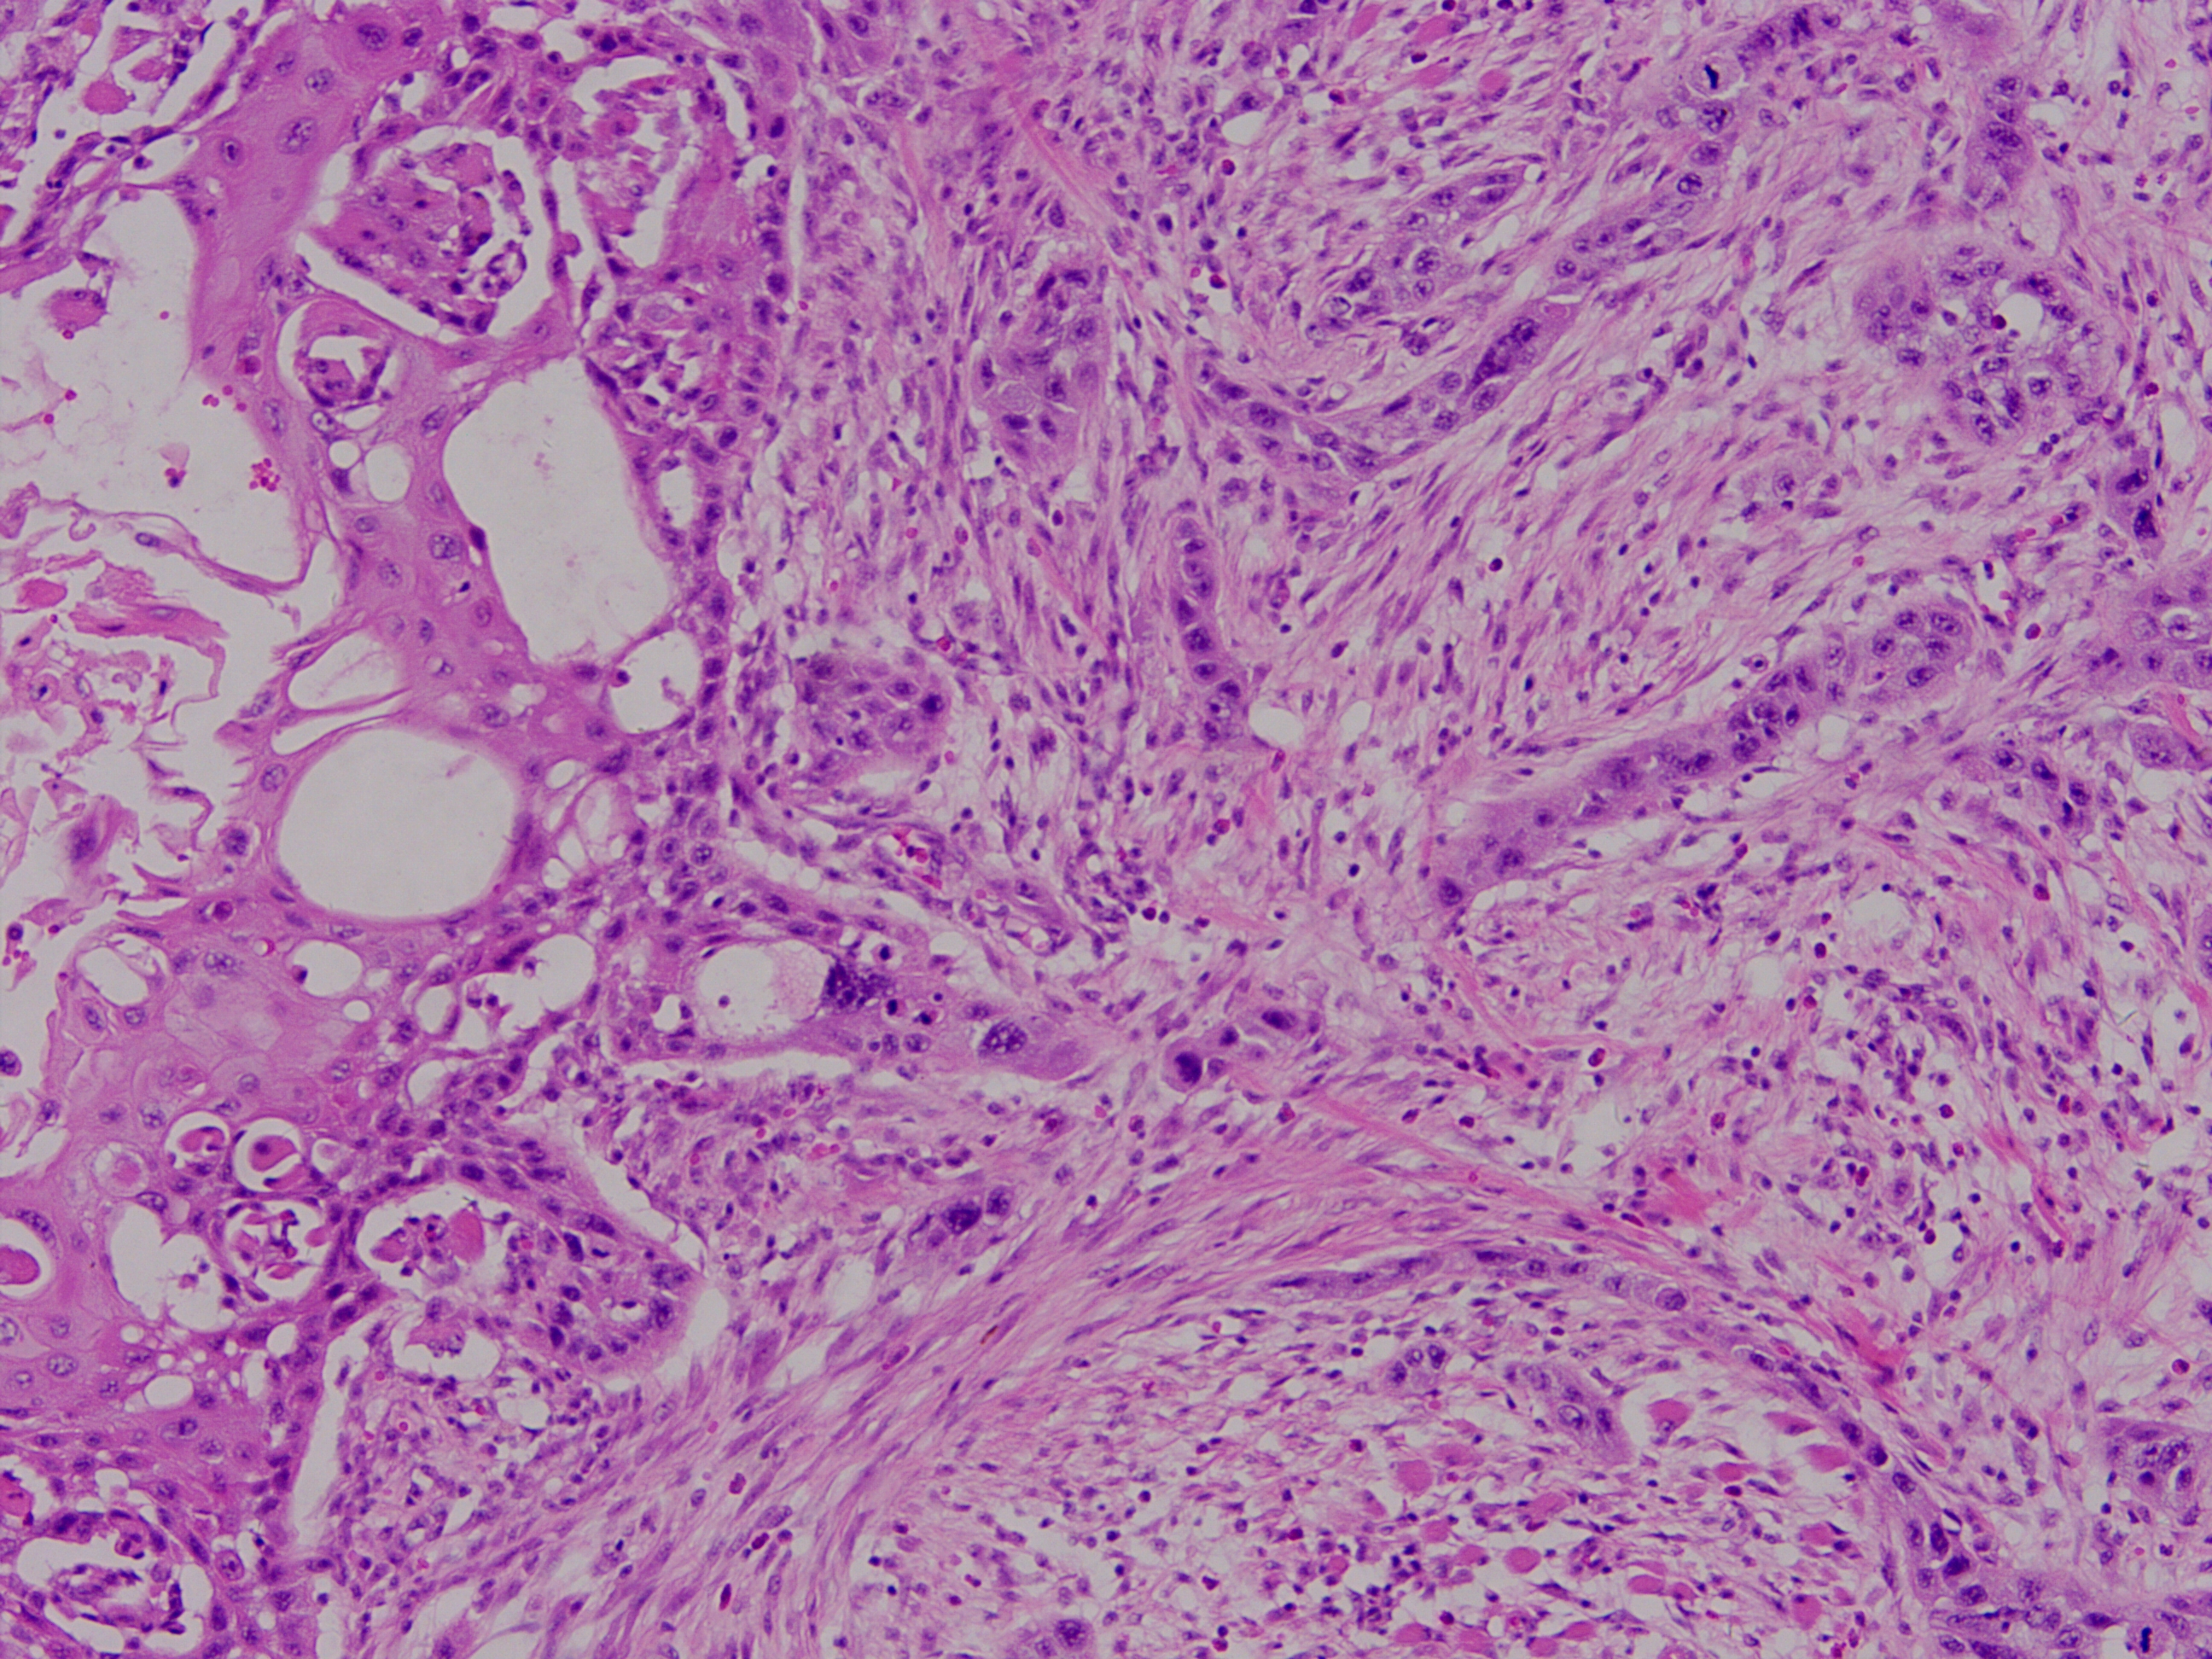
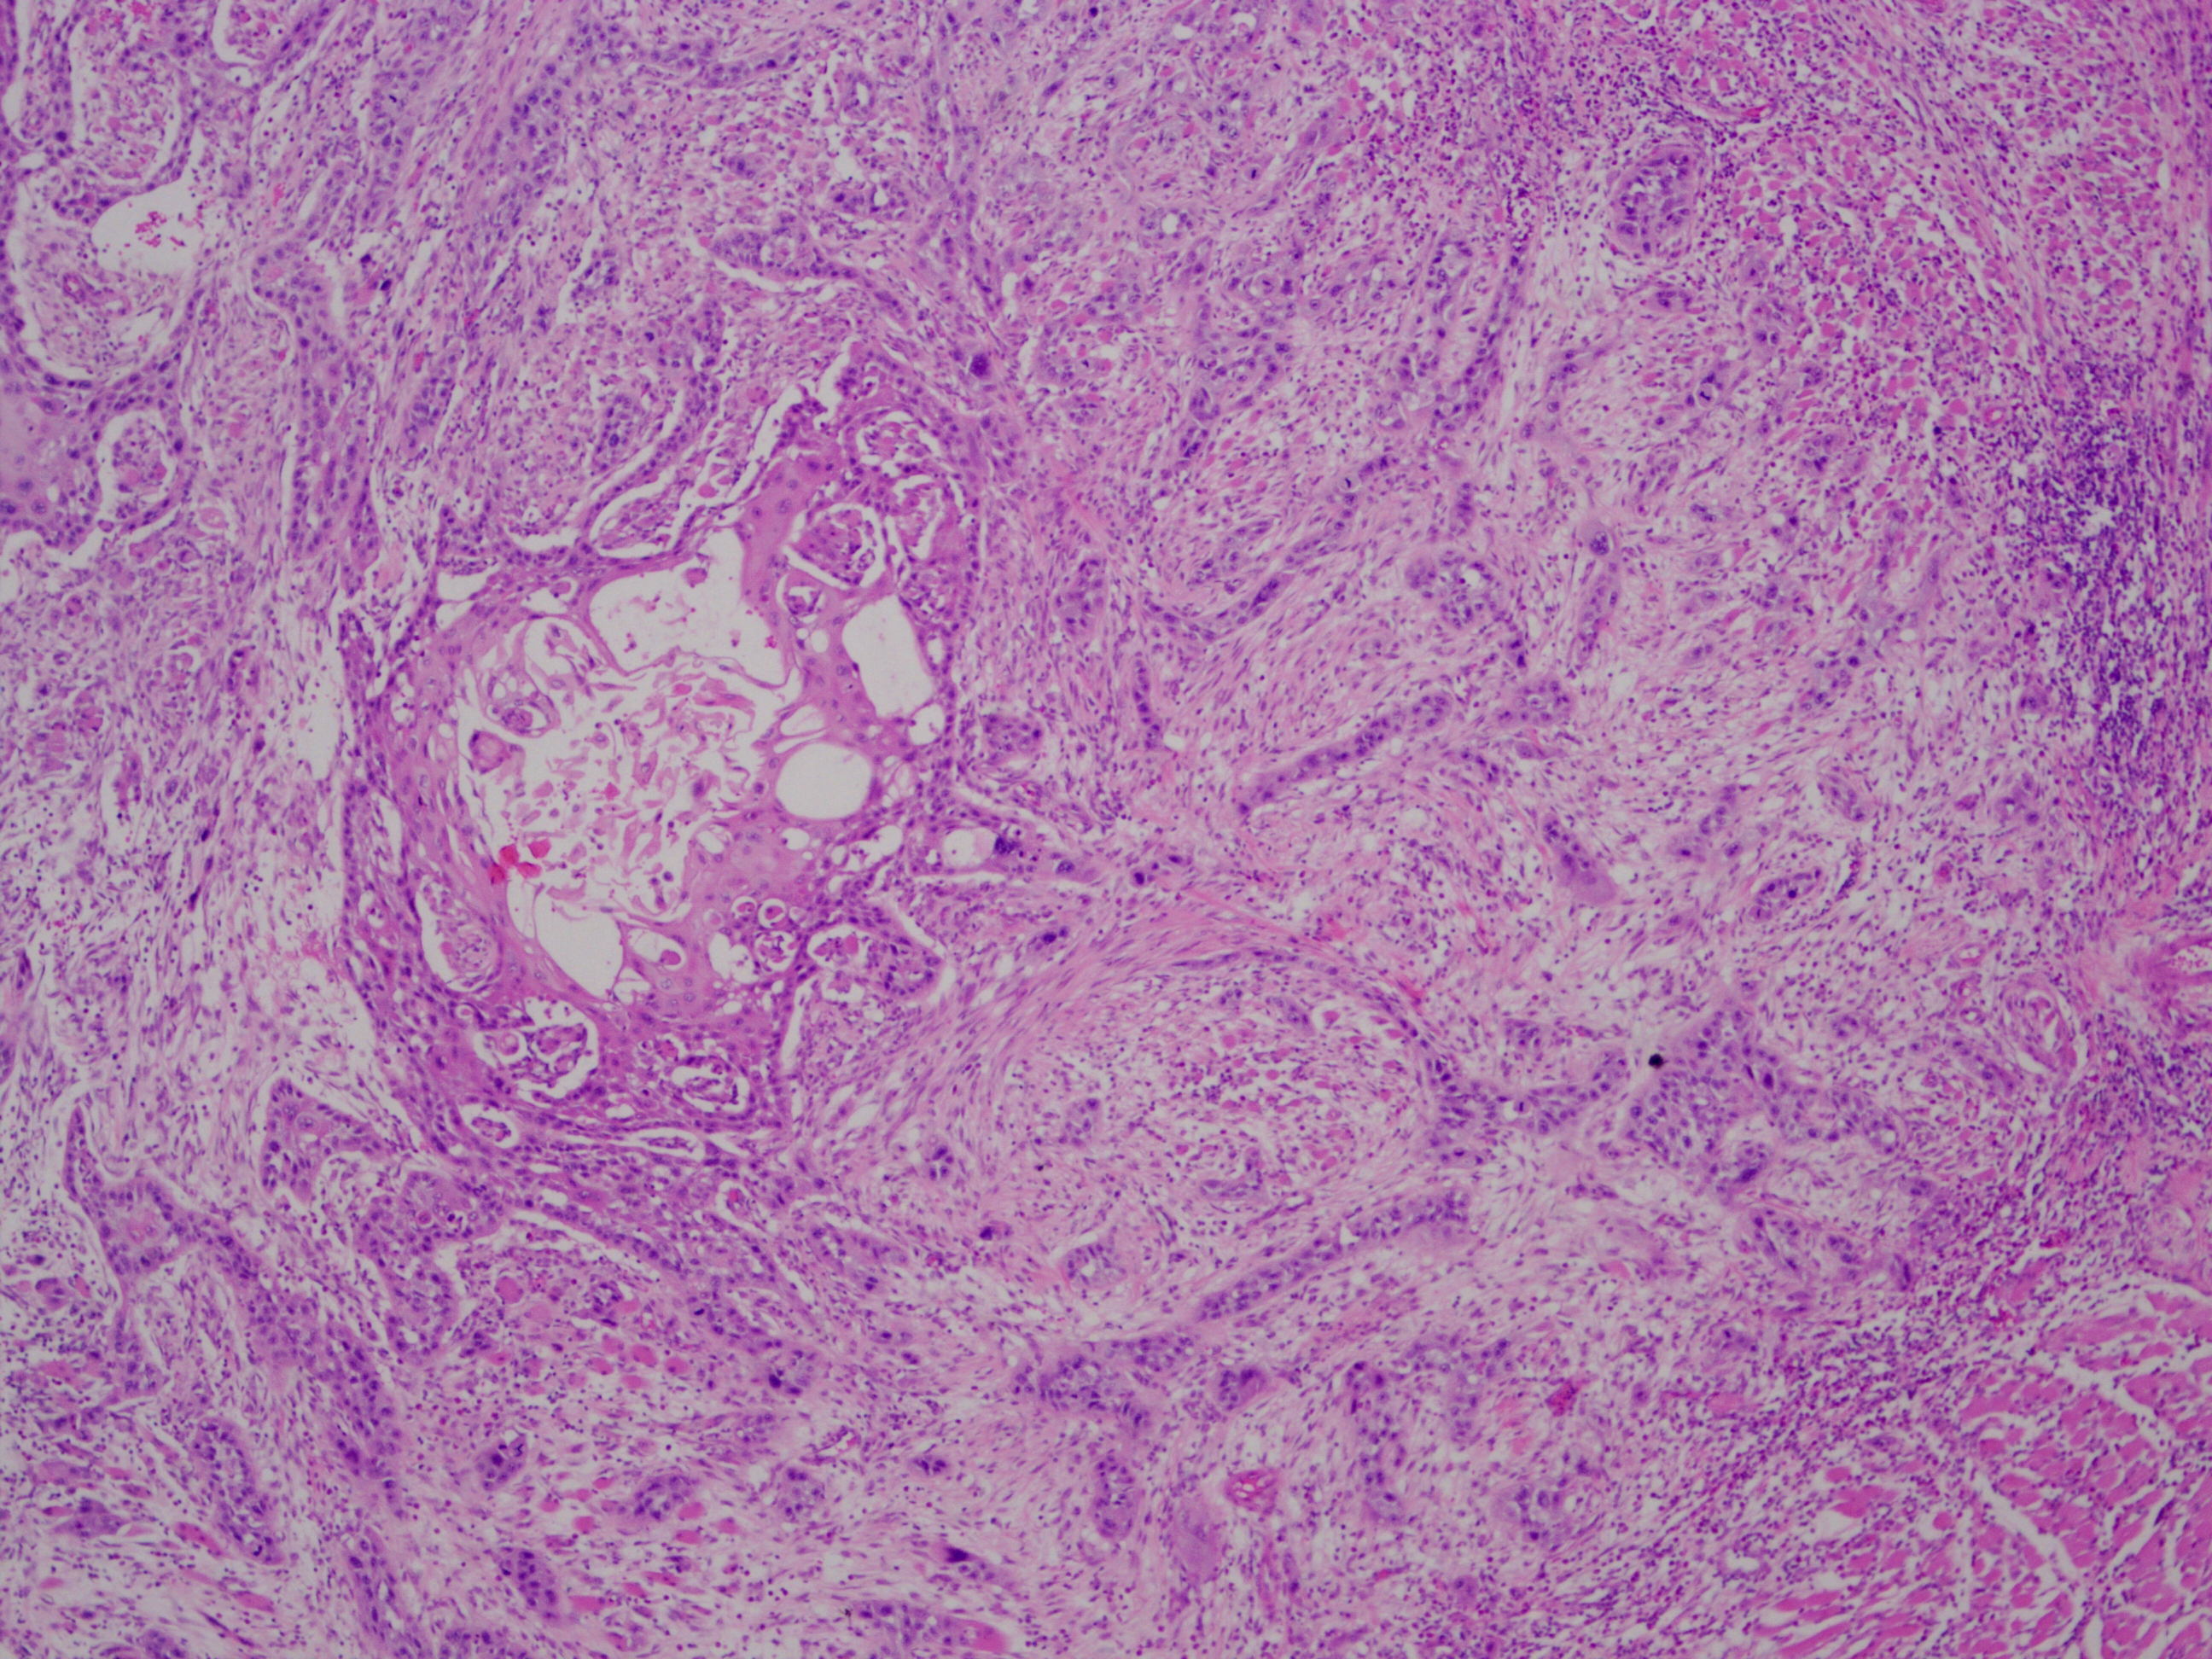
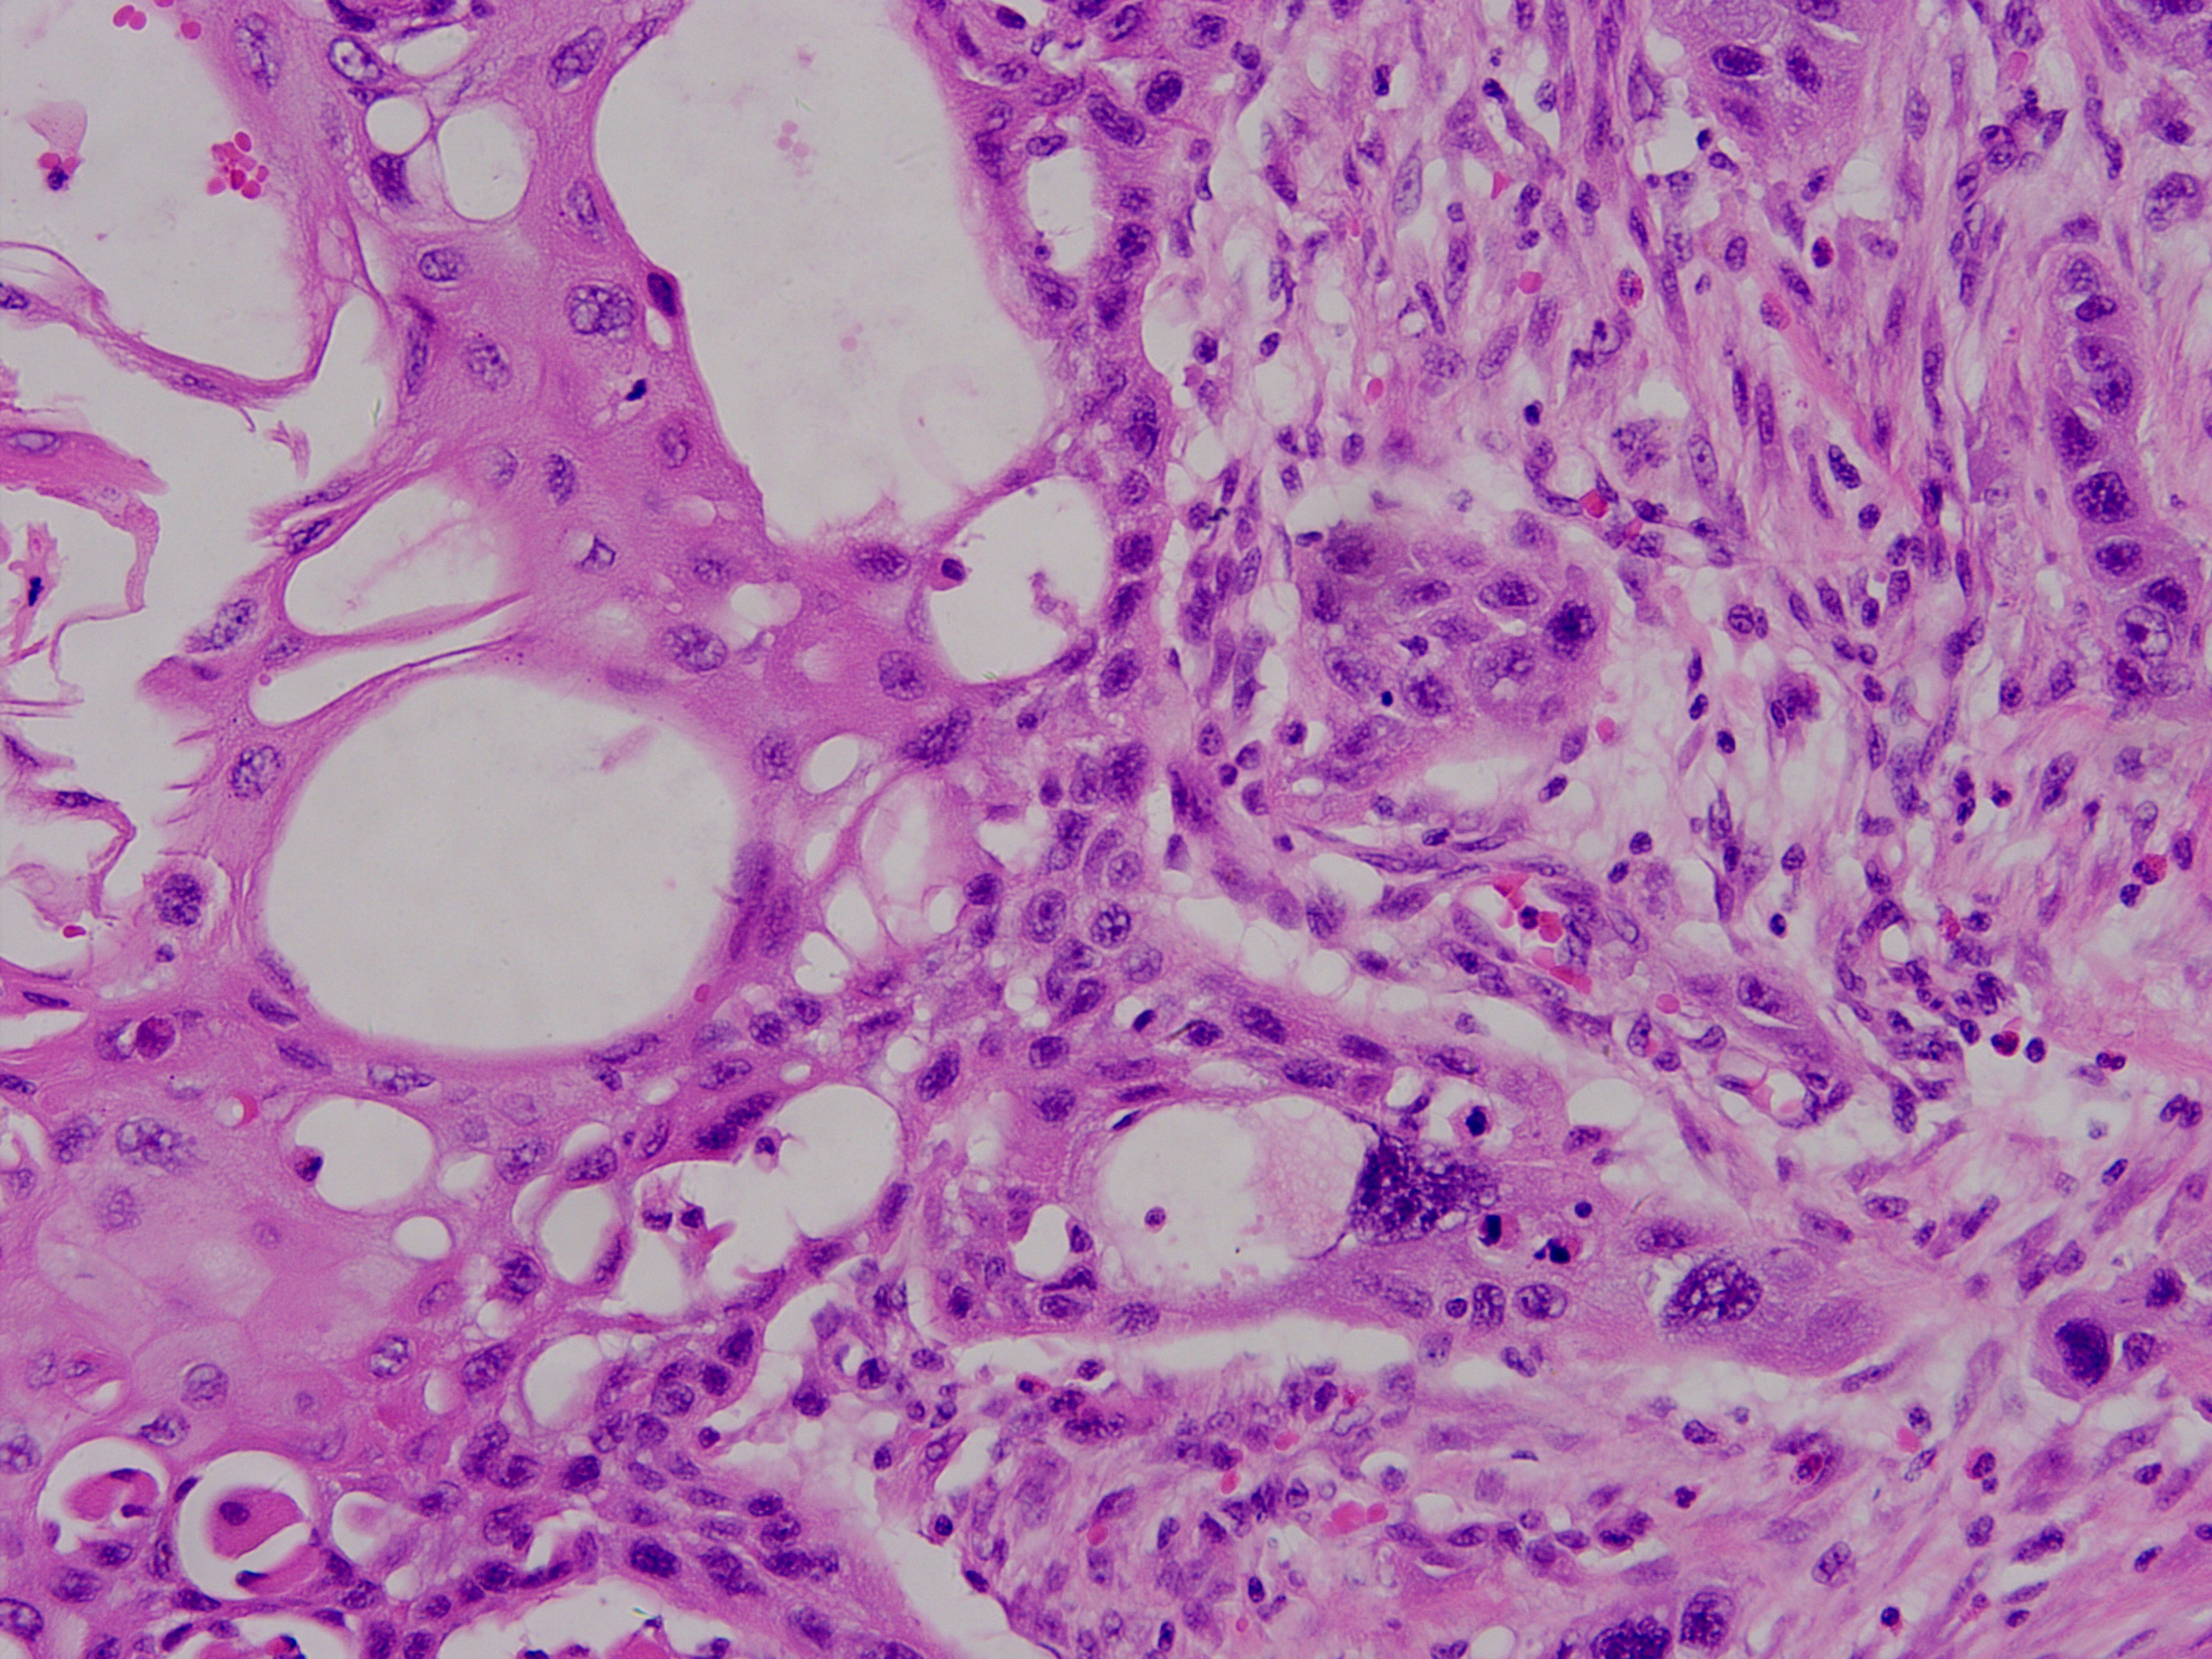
H&E-stained tissue from a patient who had surgery for a lesion of the tongue. The photos show the tumor core using 10x, 4x and 20x objectives, in that order.
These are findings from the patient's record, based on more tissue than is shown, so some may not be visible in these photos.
The patient's tumor was reported as squamous cell carcinoma, moderately differentiated. The patient's record lists perineural invasion. No evidence of intravascular tumor emboli or metastasis to head and neck lymph nodes is recorded. The resection margin was negative.